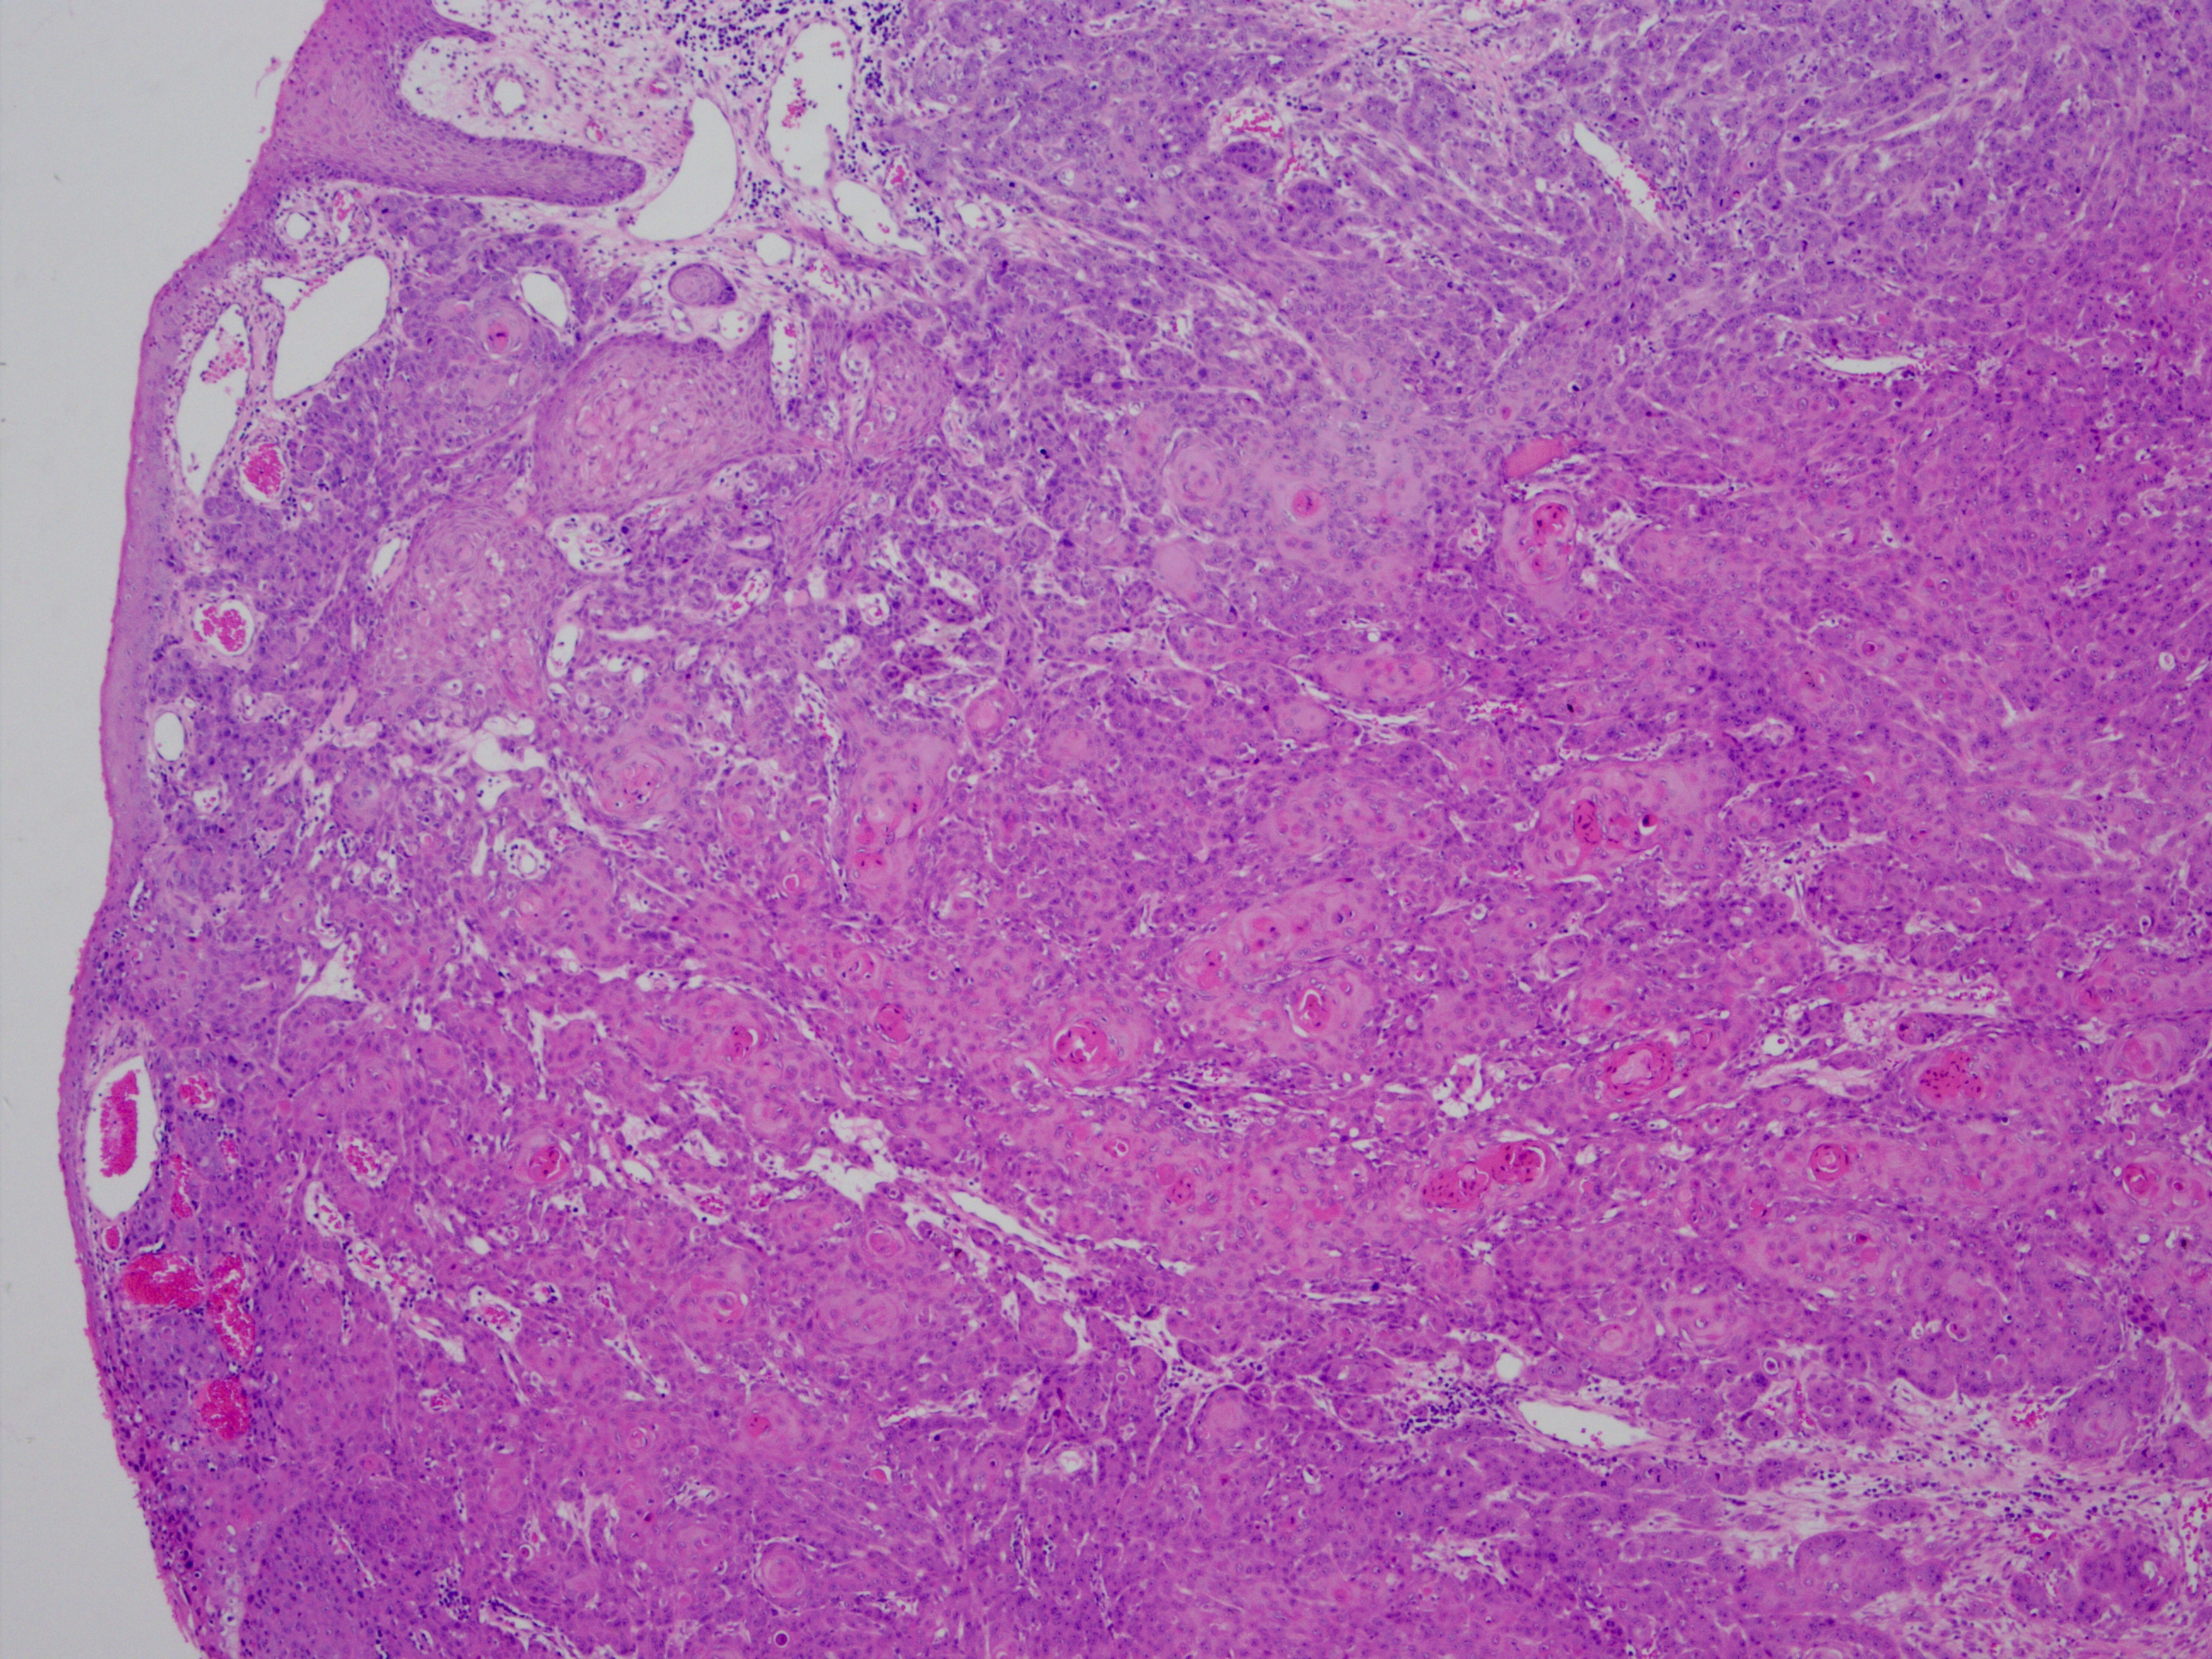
View 1: 4× objective.
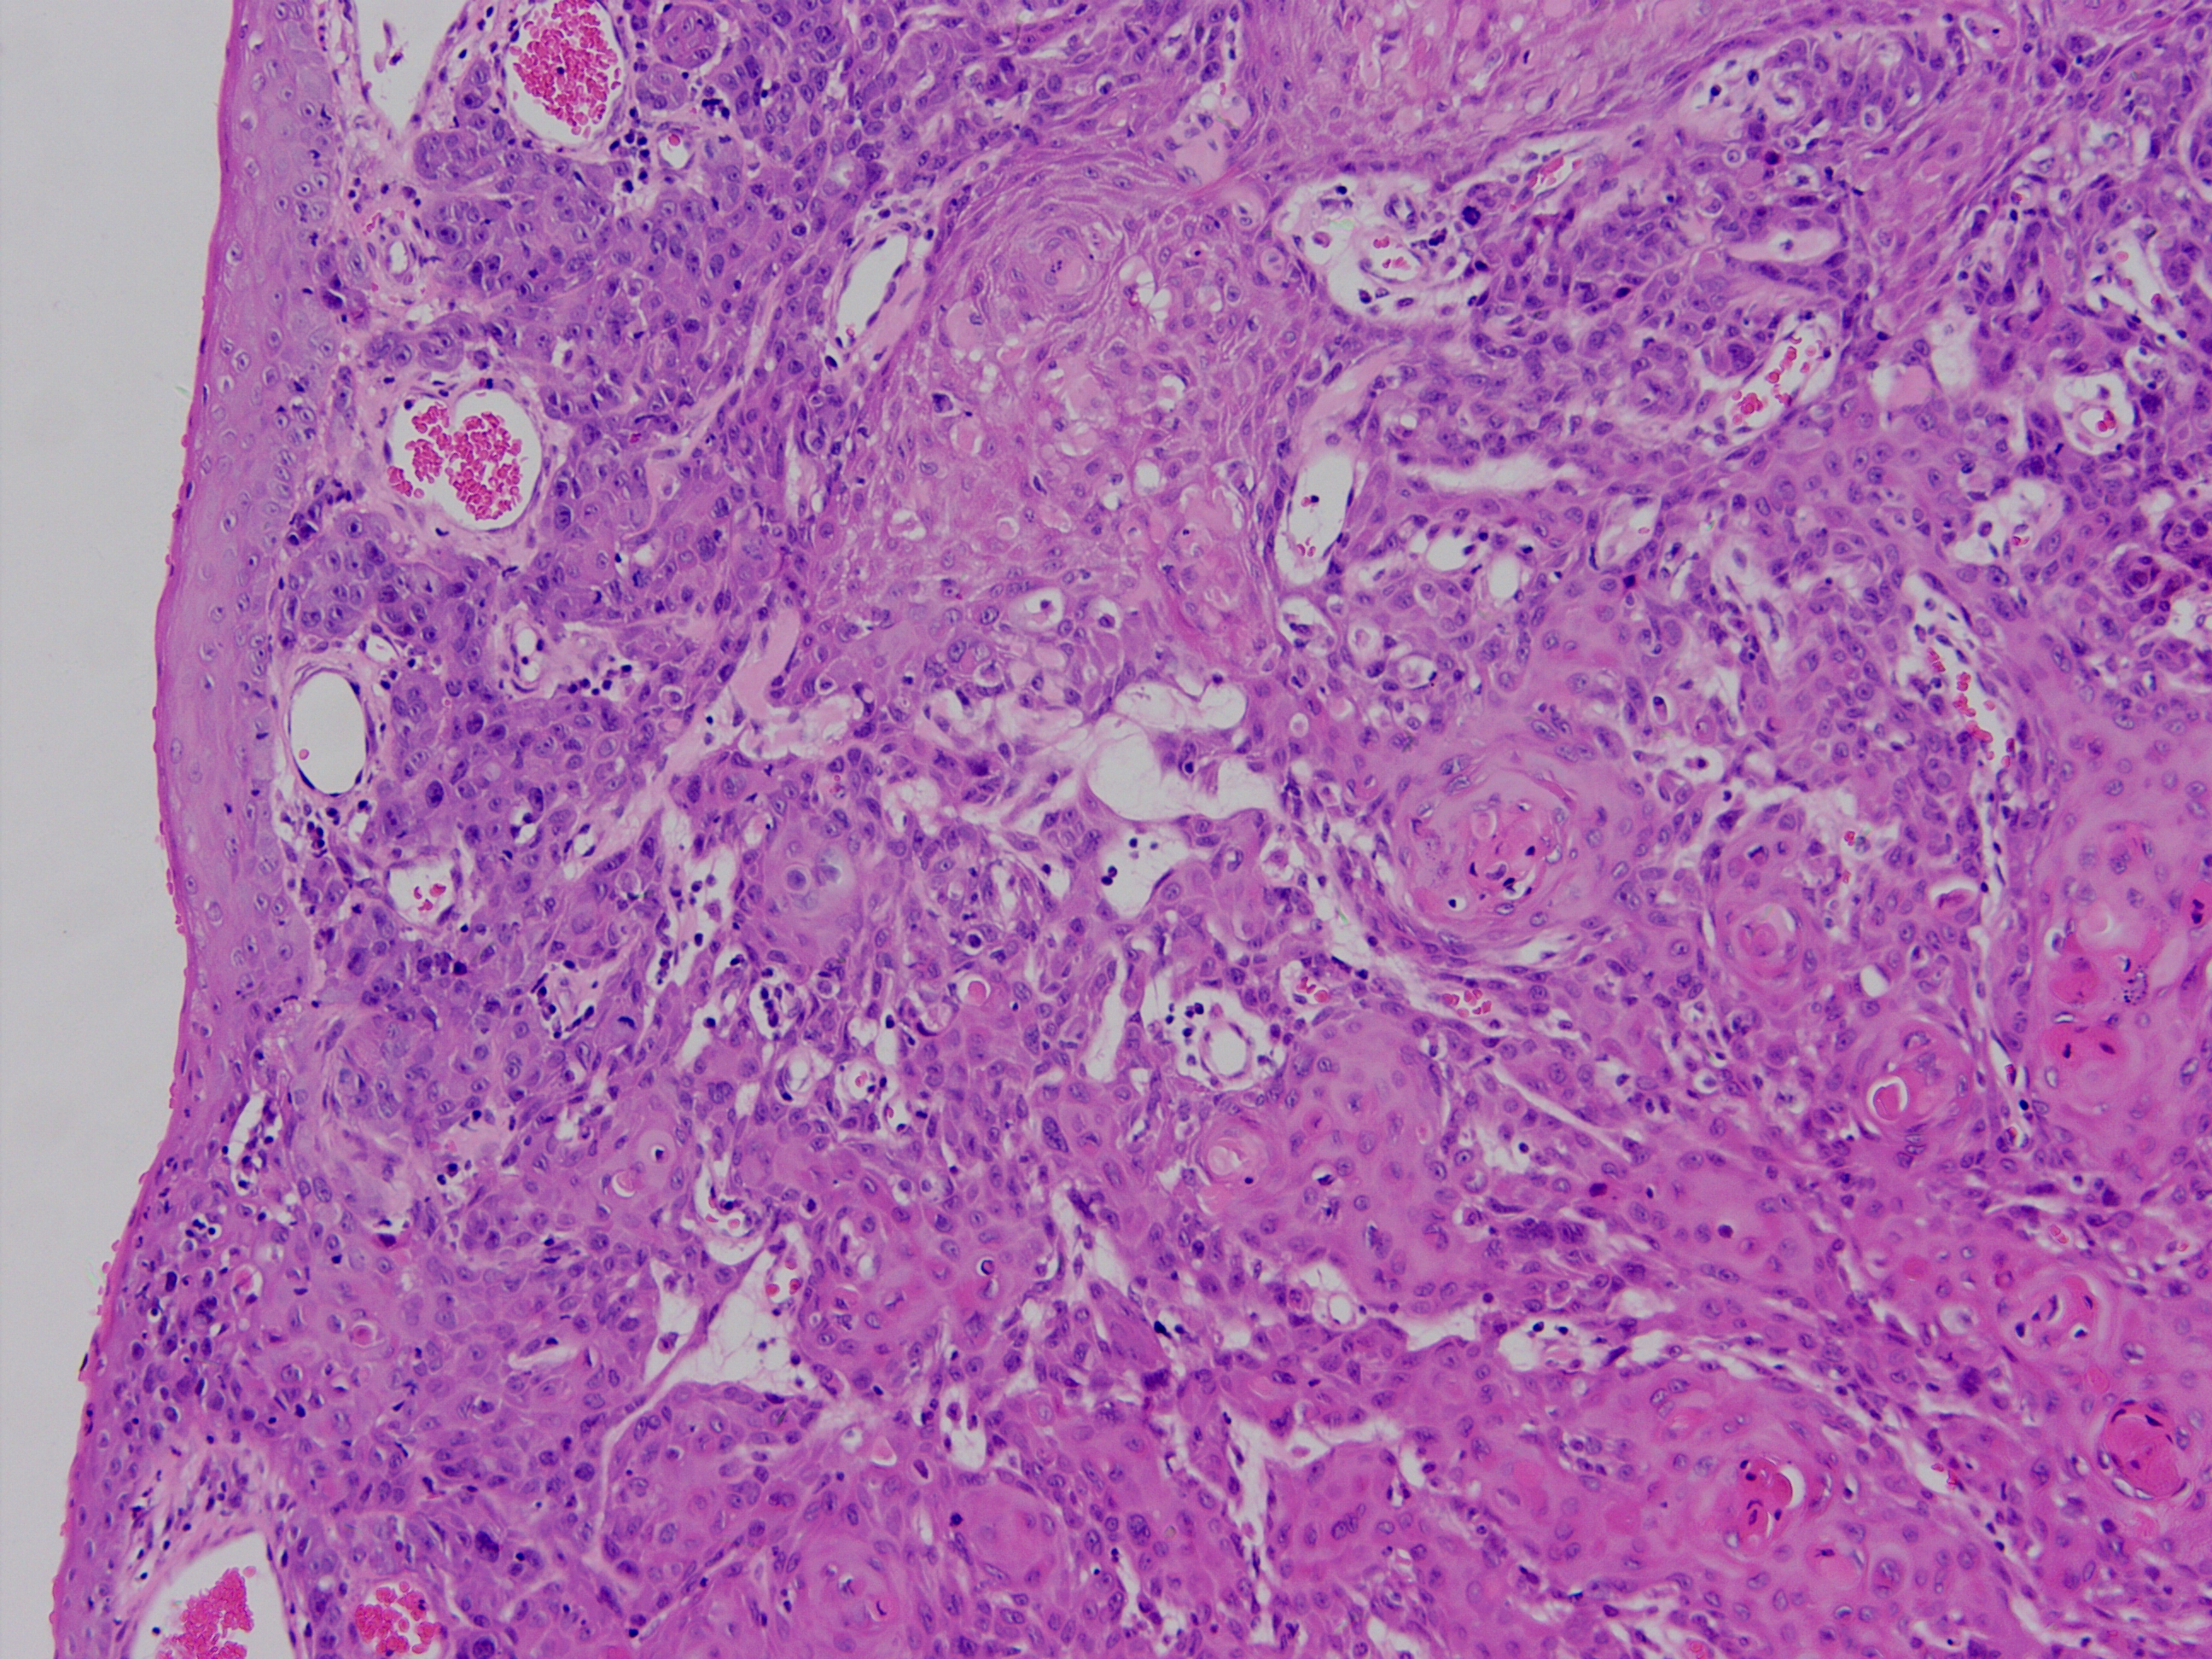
View 2: 10× objective.
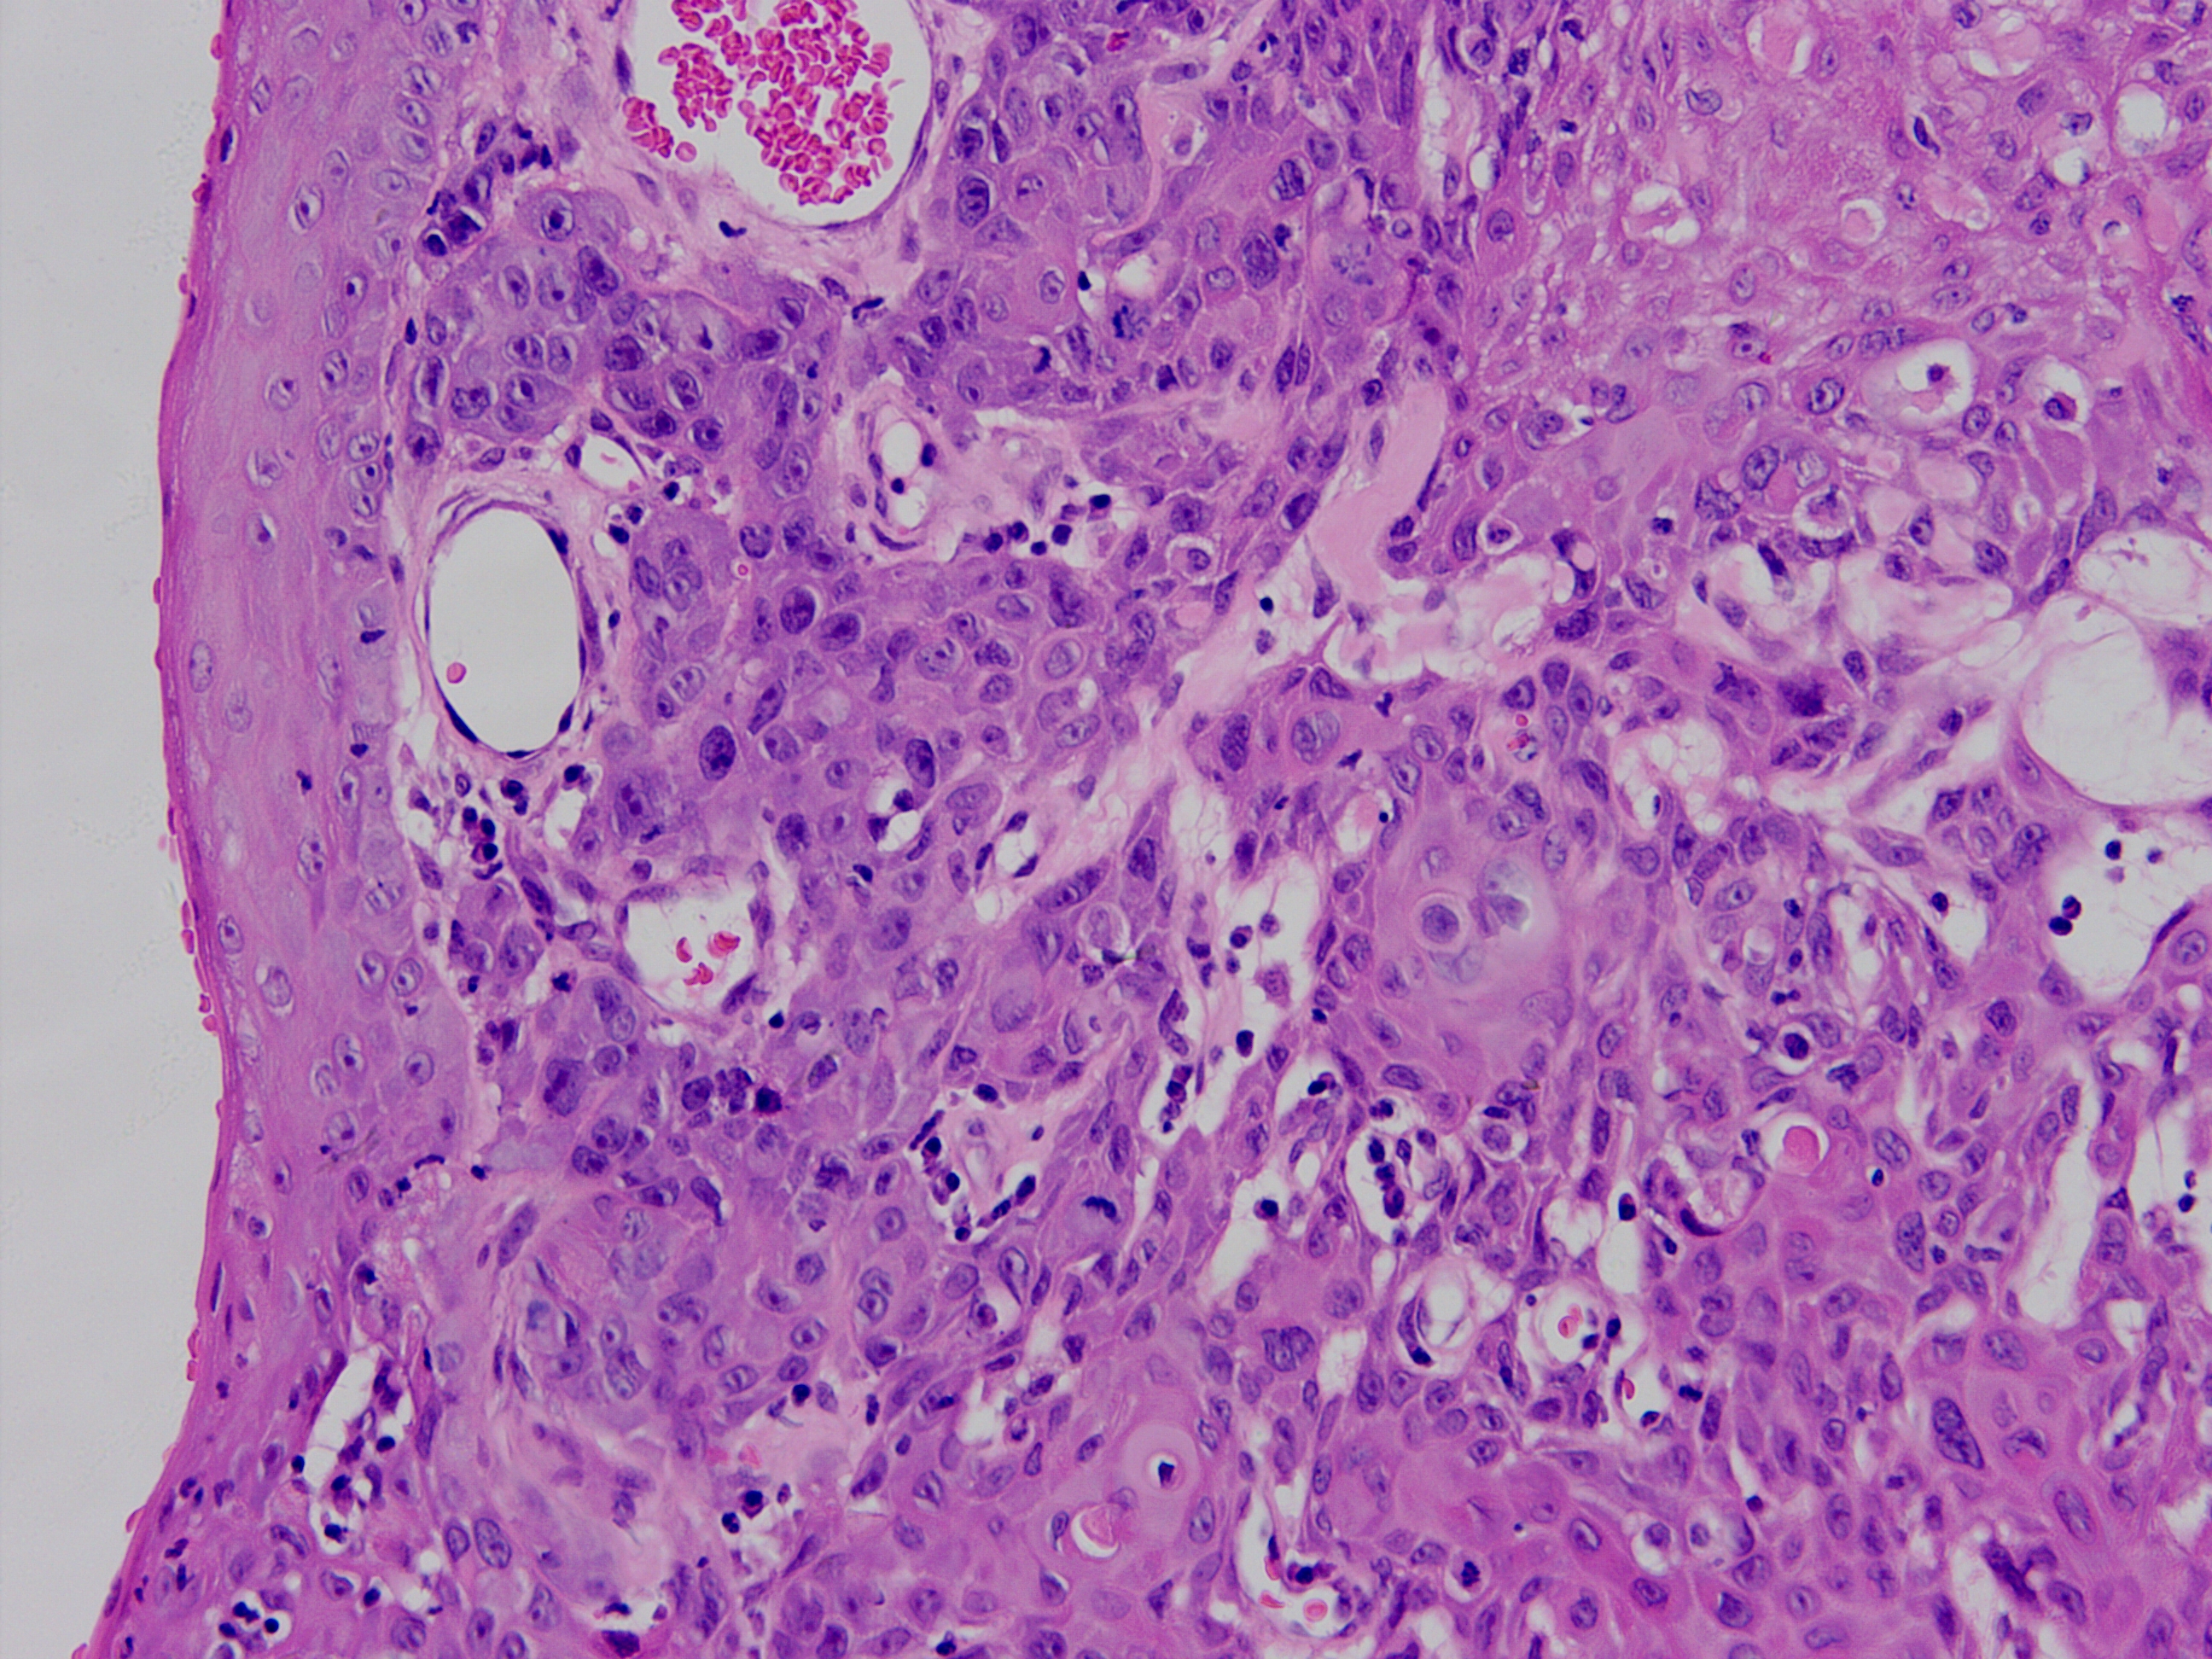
View 3: 20× objective.
Light microscopy, hematoxylin and eosin stain, tissue from the gingiva or jaw. In view is the lesion.
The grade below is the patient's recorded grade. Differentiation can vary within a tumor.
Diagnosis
Squamous cell carcinoma, moderately differentiated.